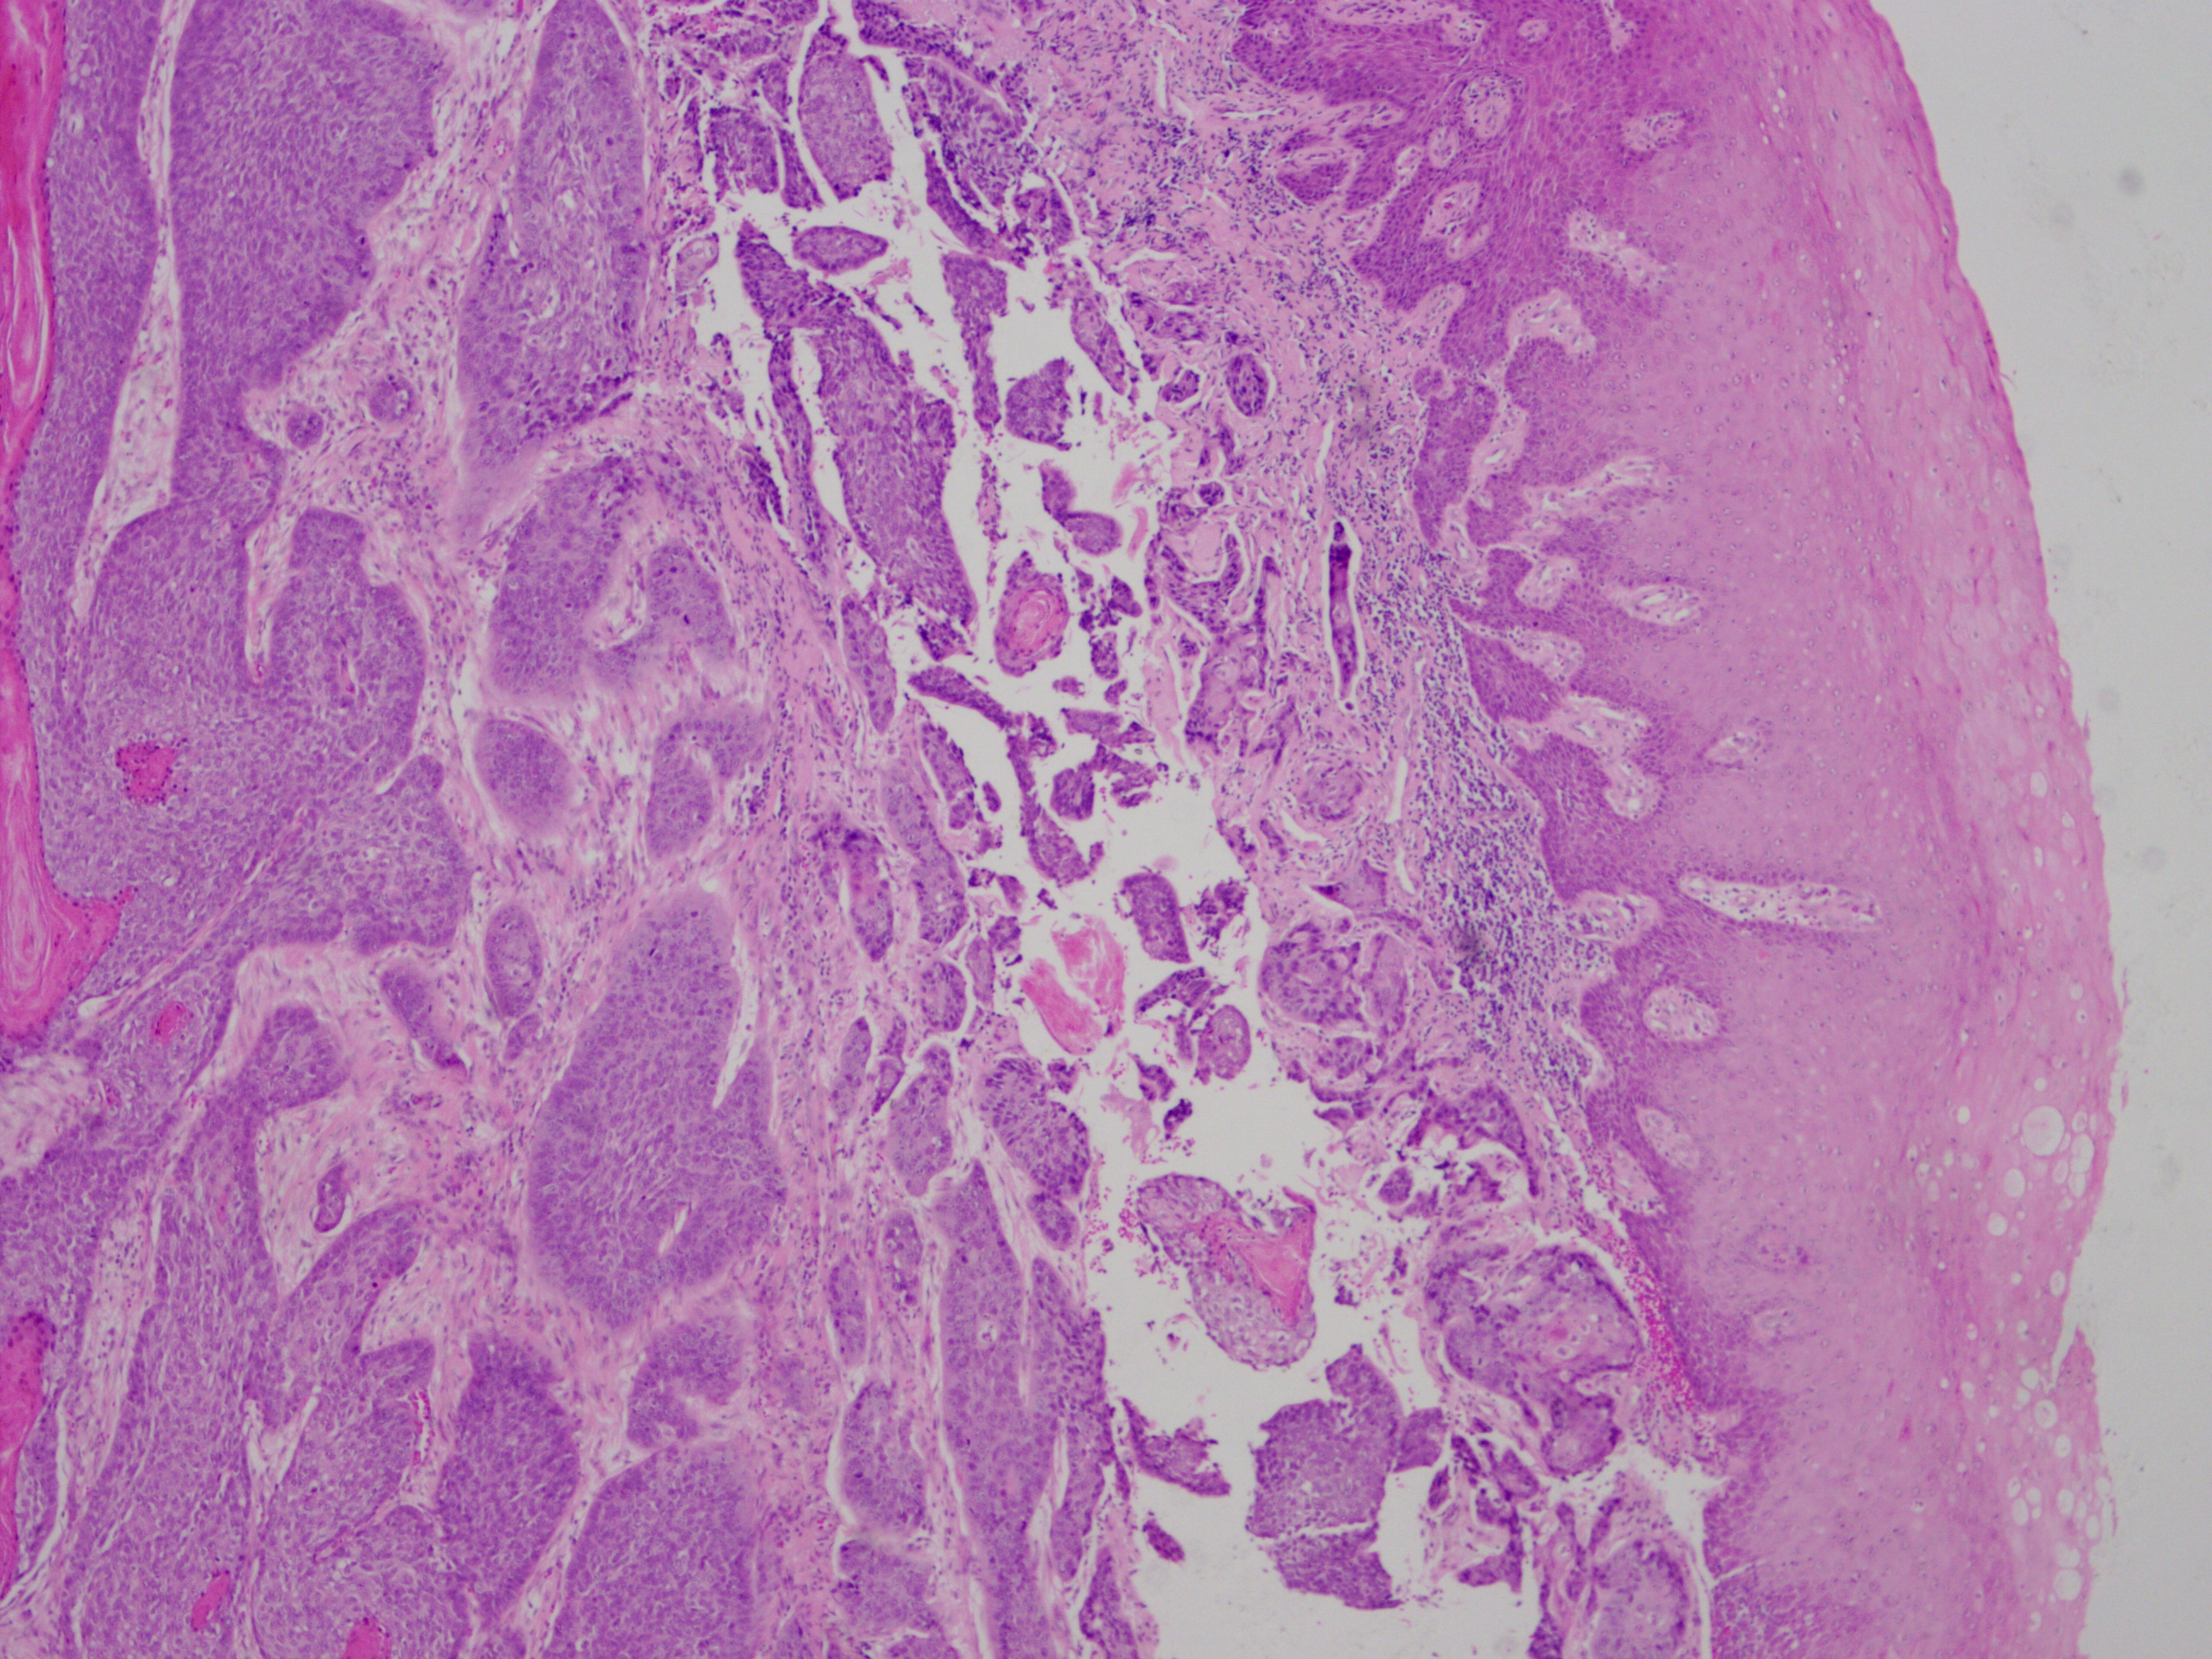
Figure 1. H&E, 4× objective.
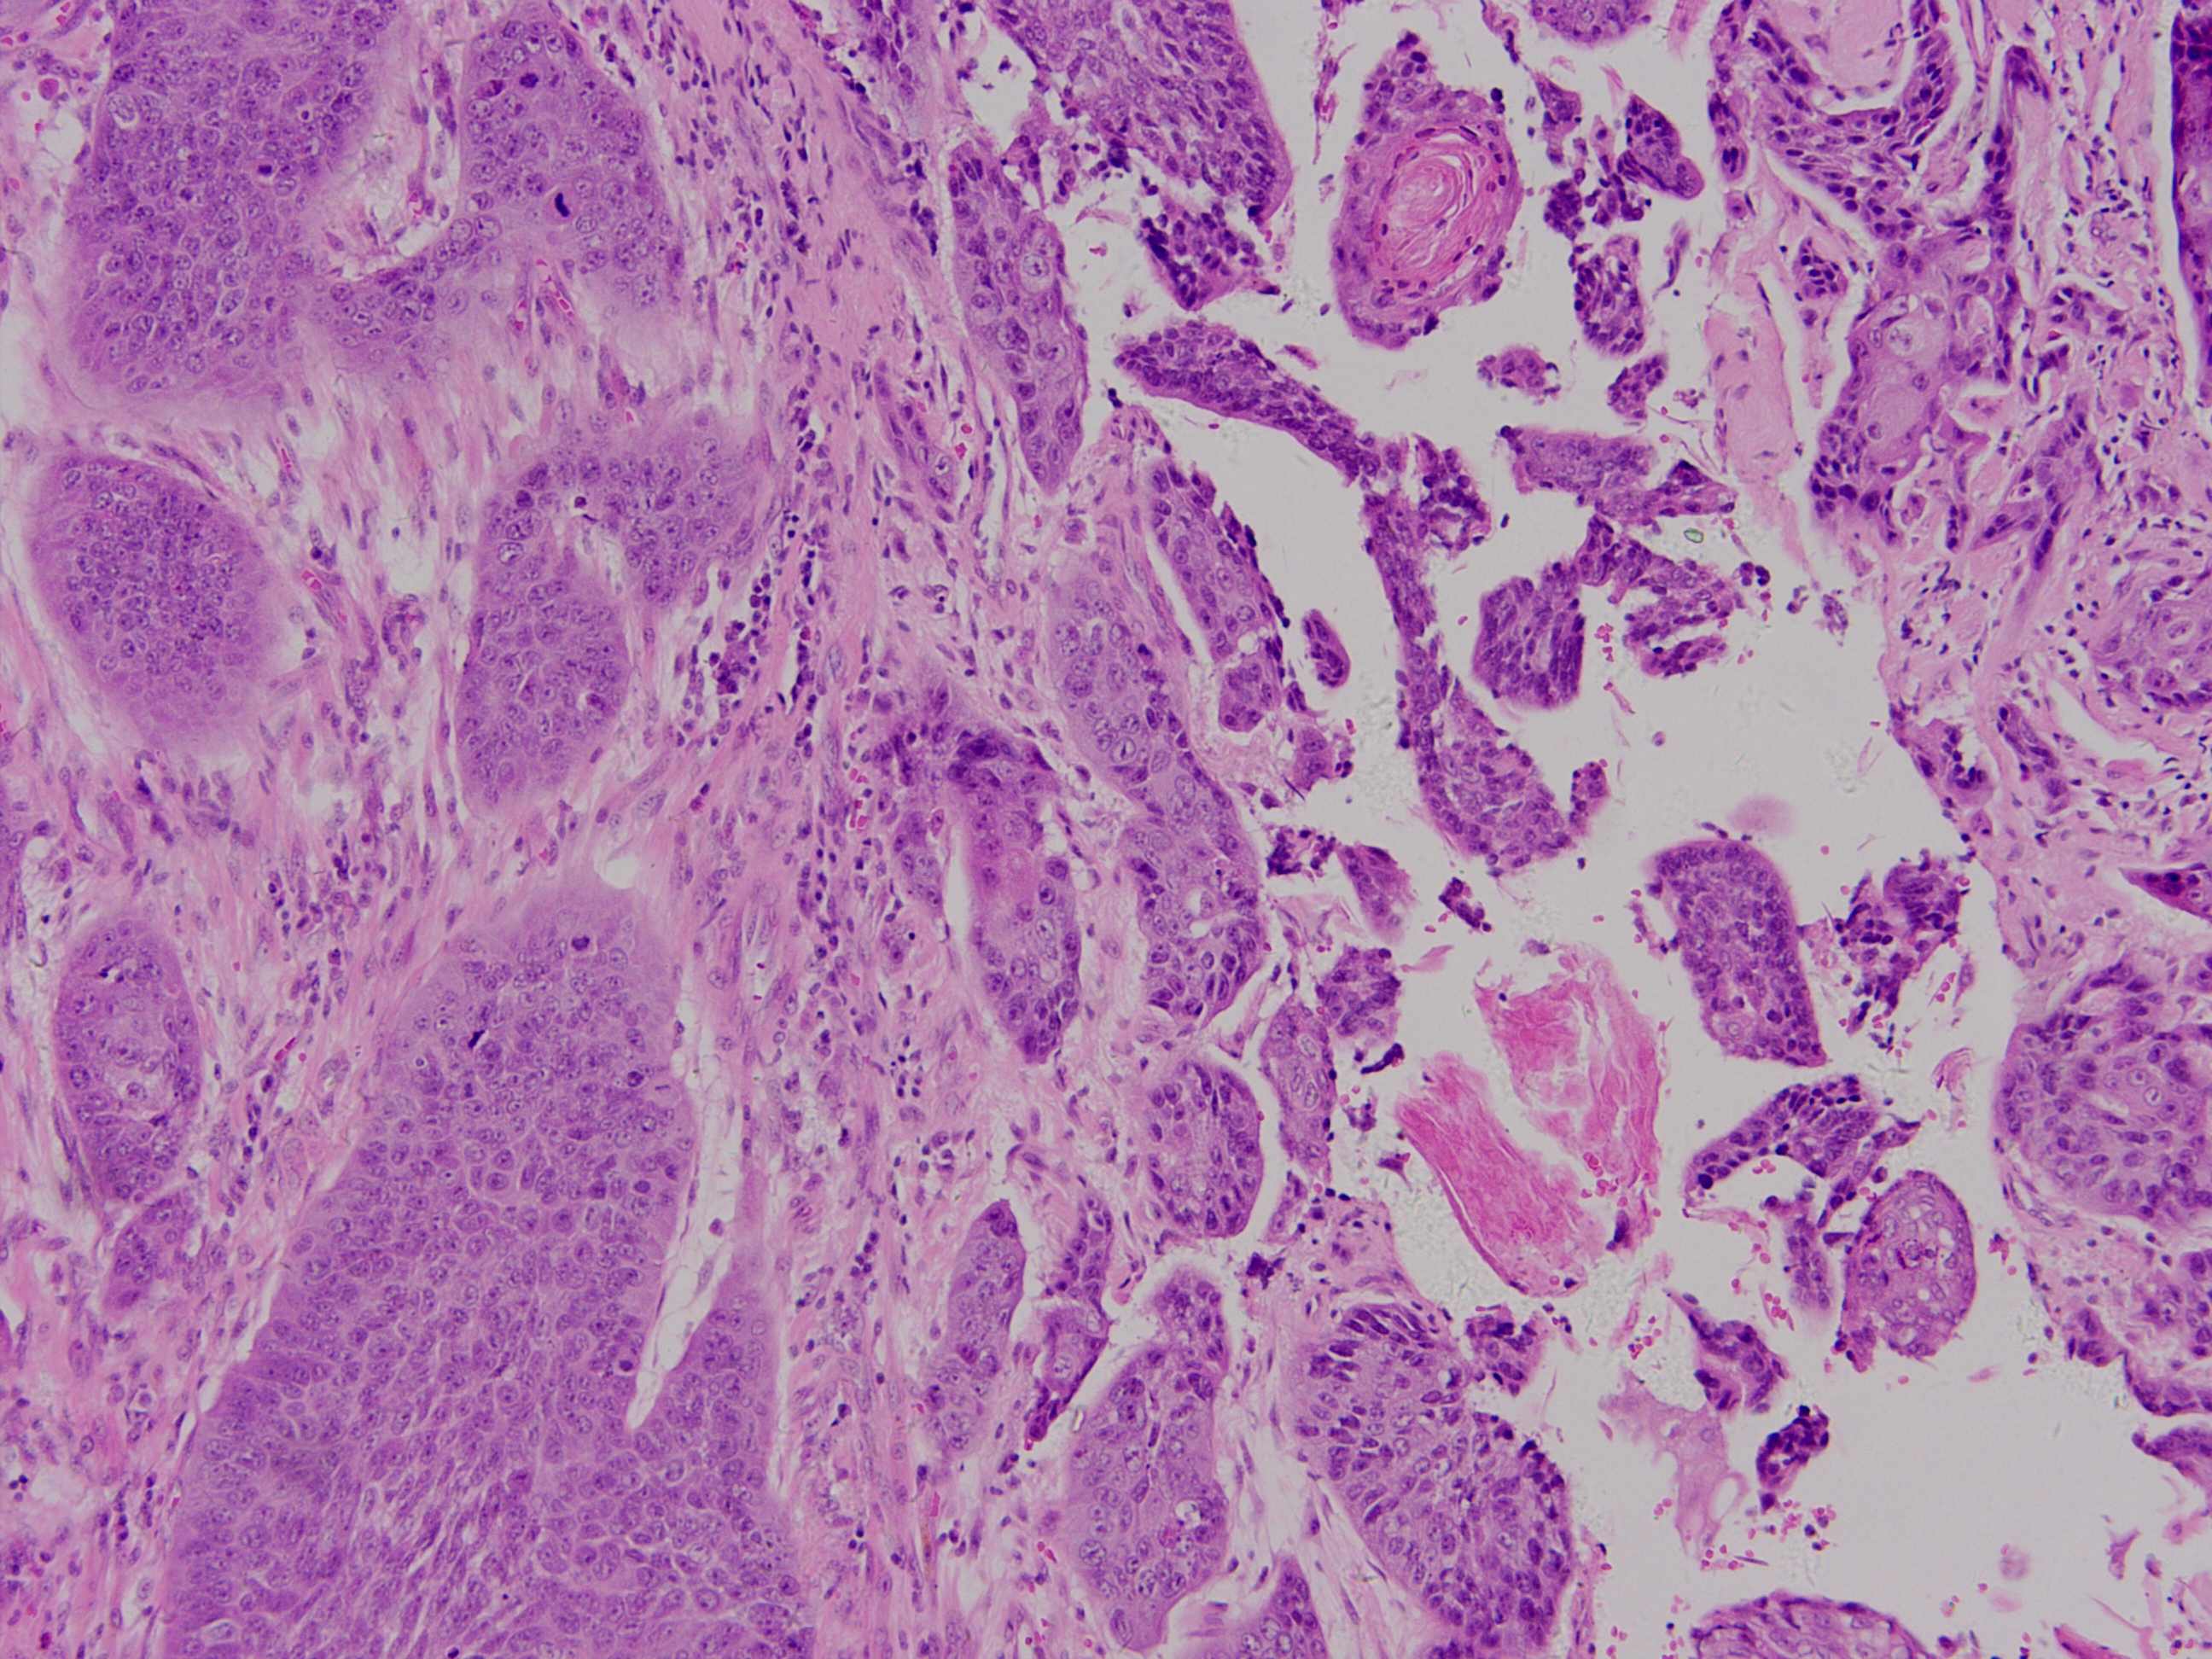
Figure 2. H&E, 10× objective.
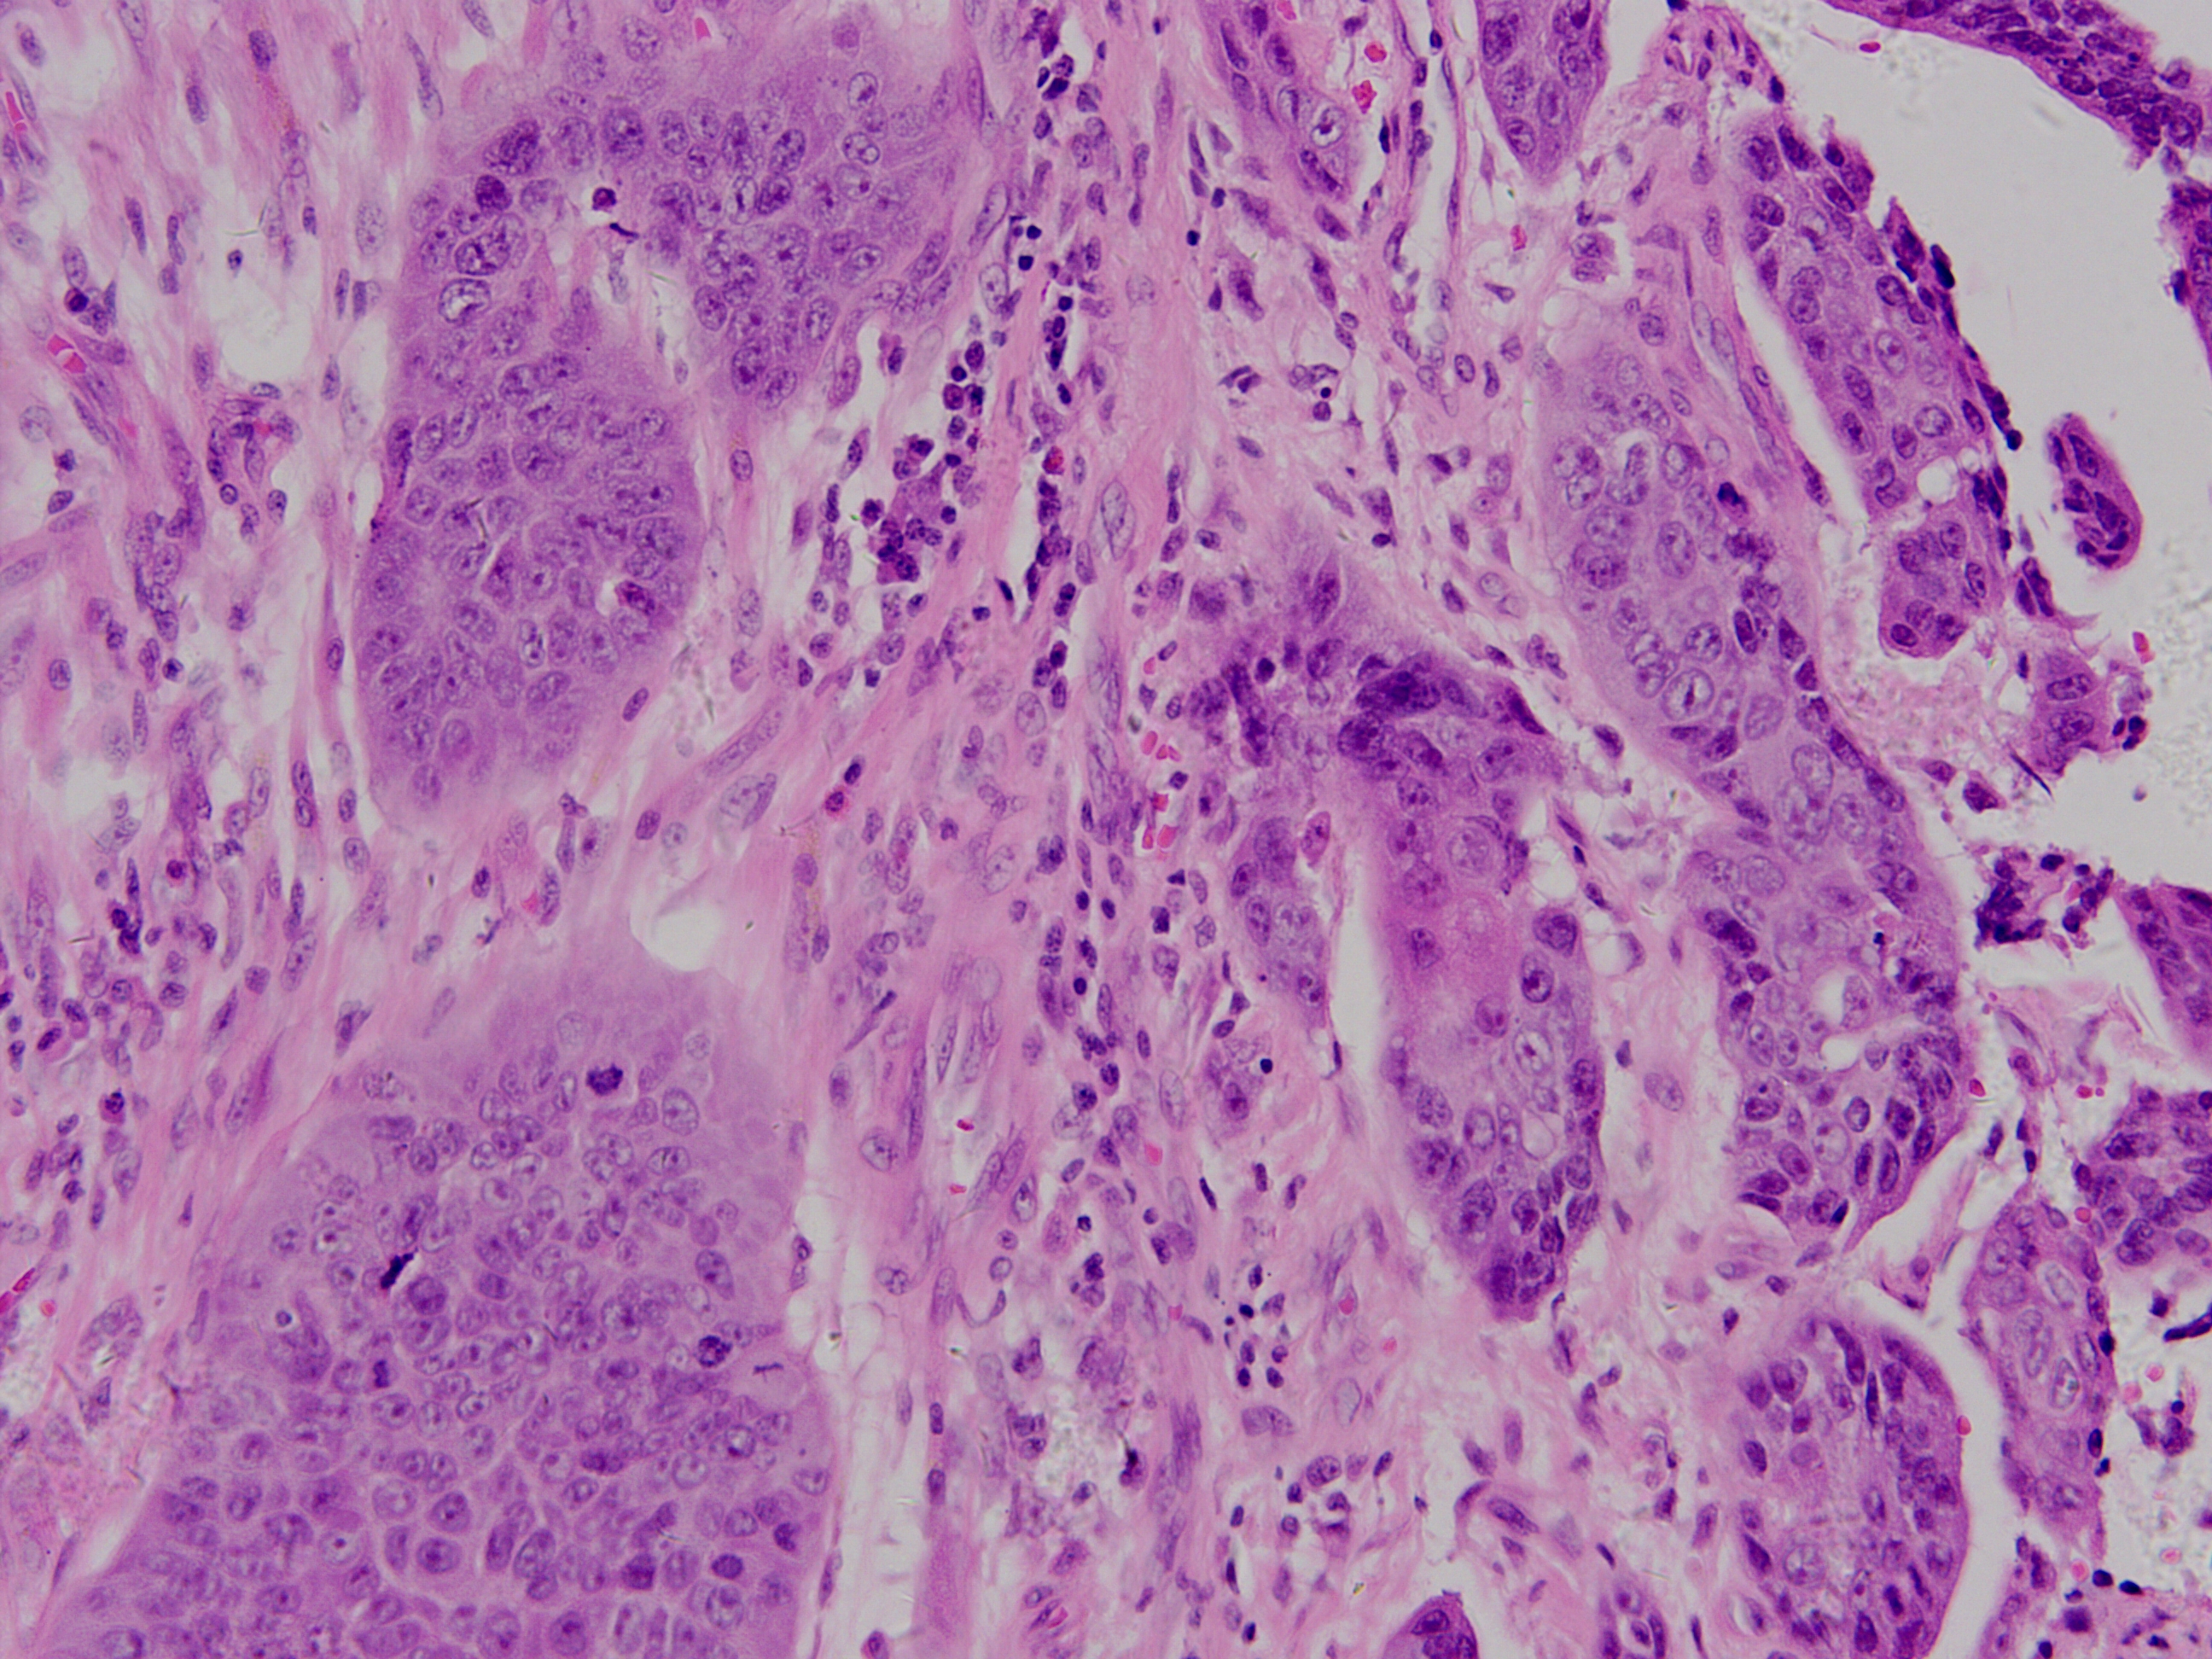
Figure 3. H&E, 20× objective.
H&E-stained tissue from a patient who had surgery for a lesion of the tongue. The photos show the tumor.
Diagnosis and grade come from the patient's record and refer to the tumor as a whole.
Diagnosis: squamous cell carcinoma
Differentiation: moderately differentiated